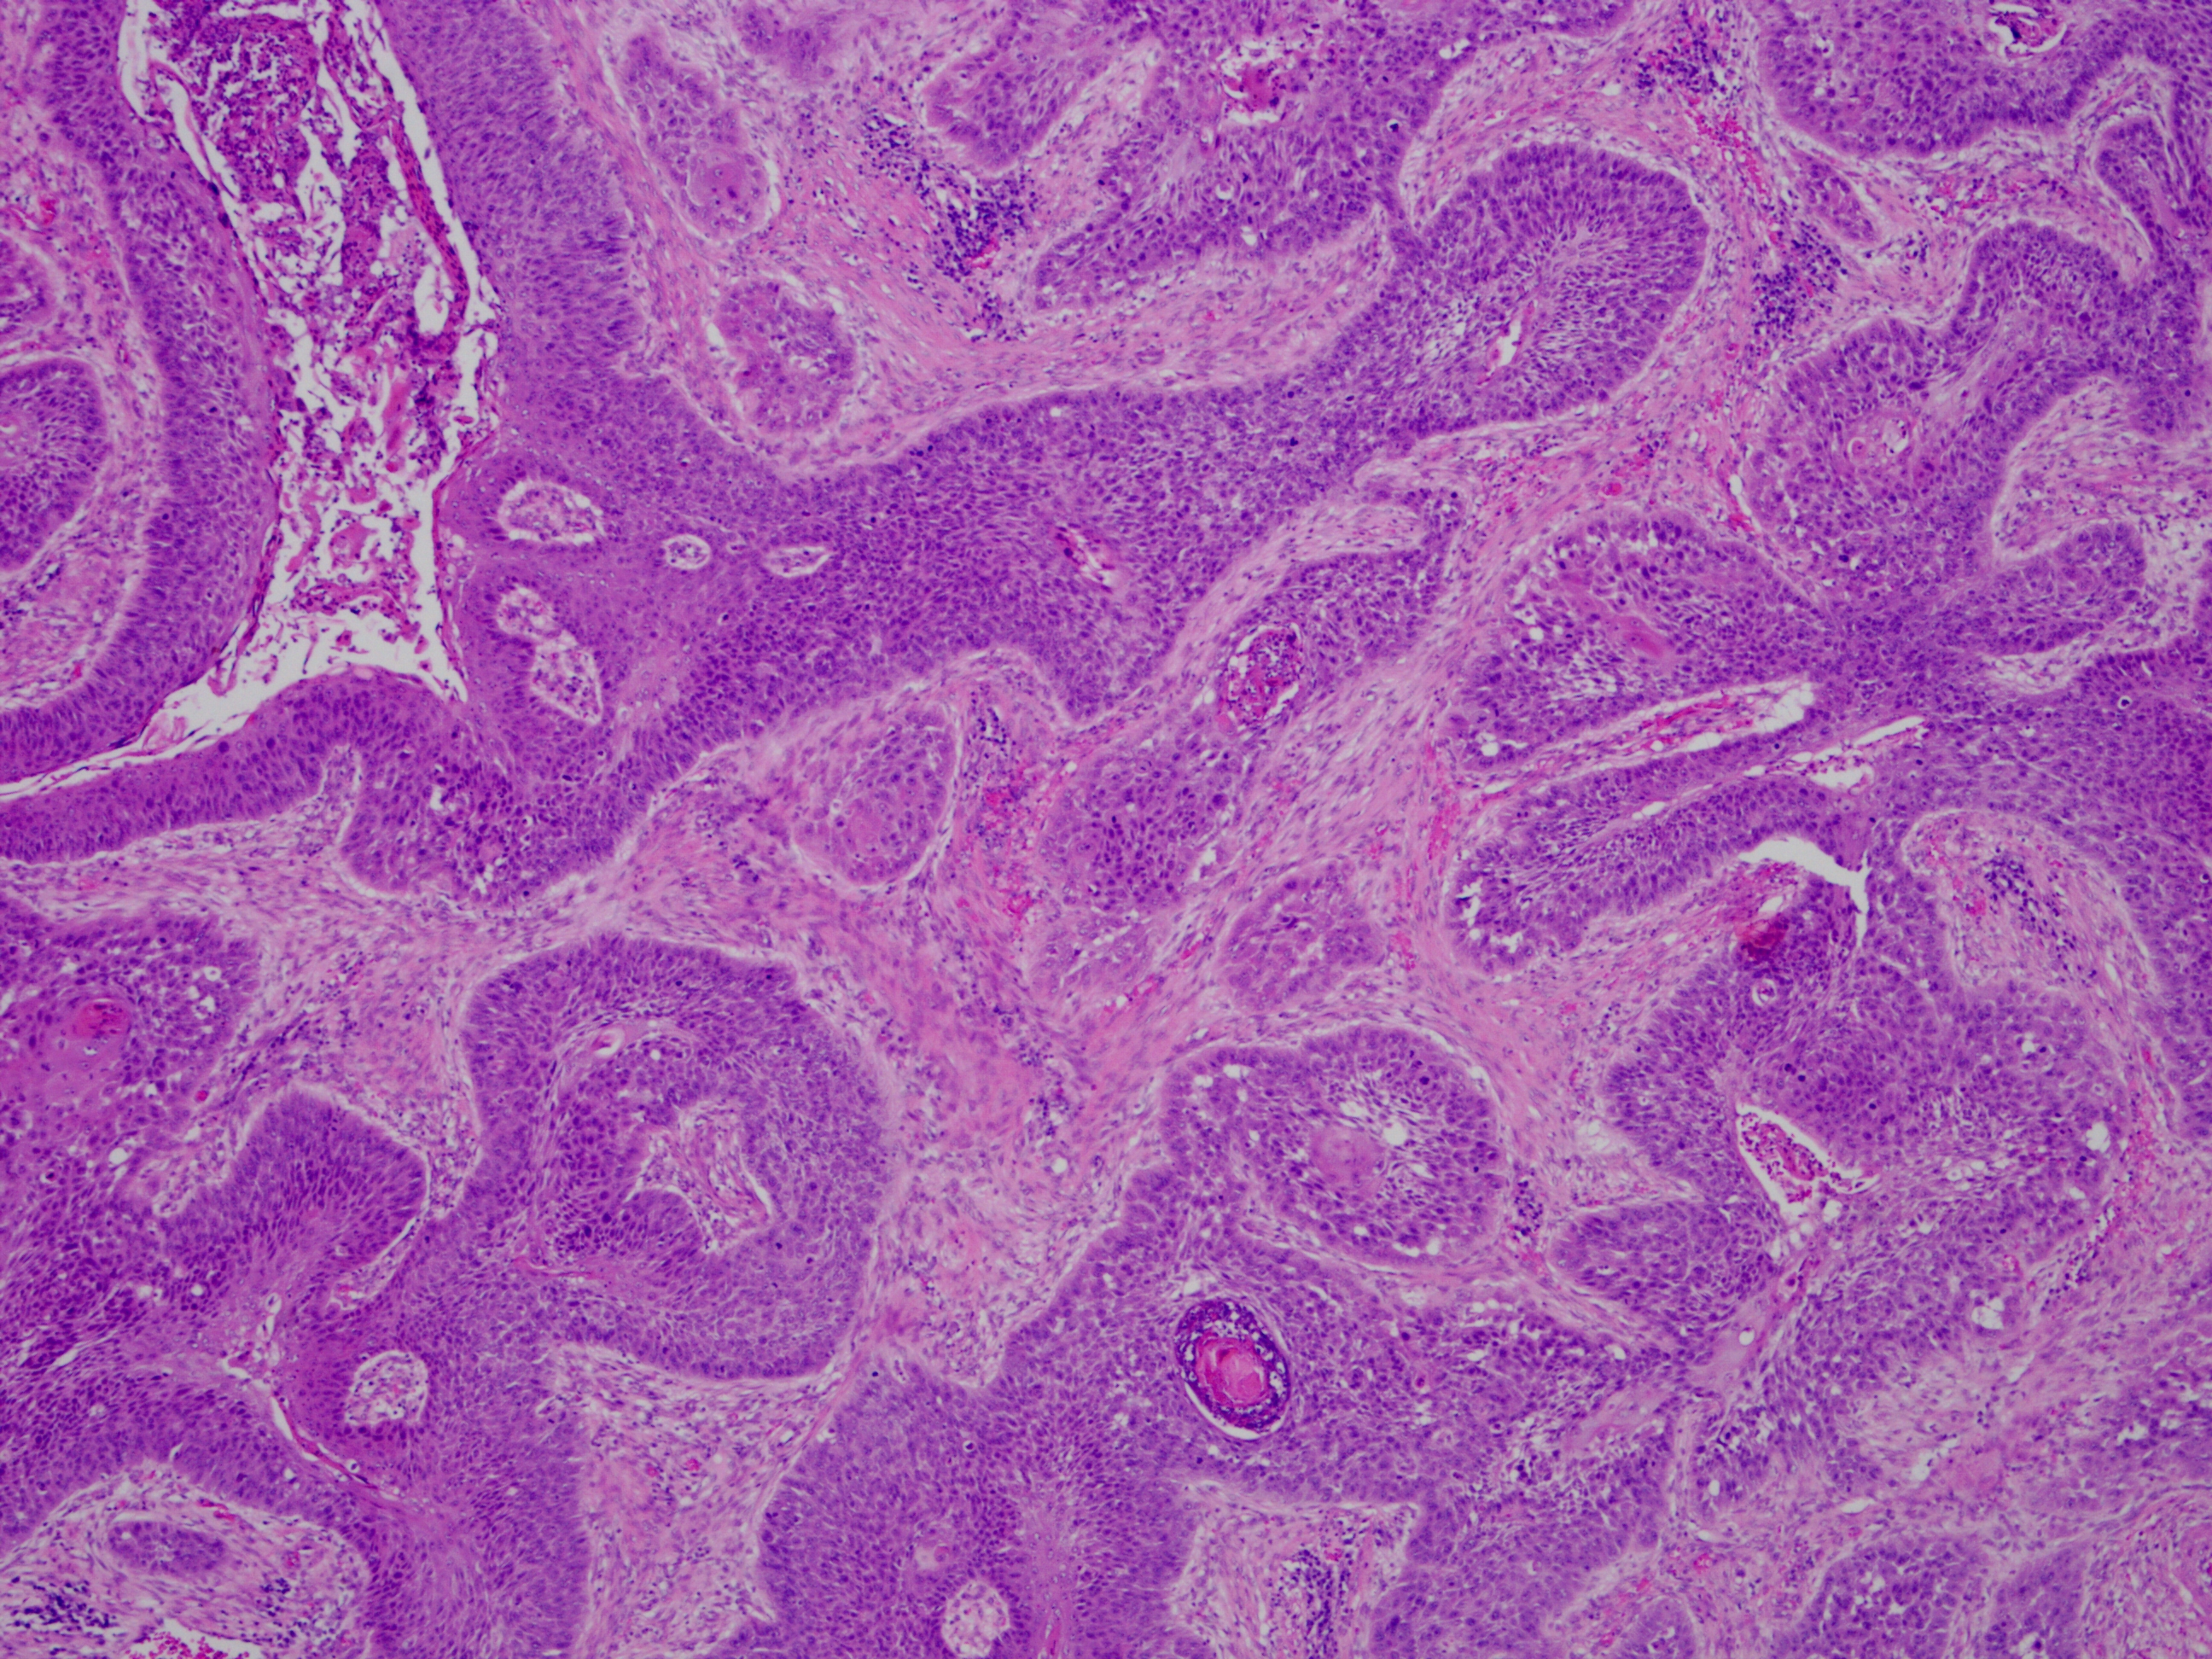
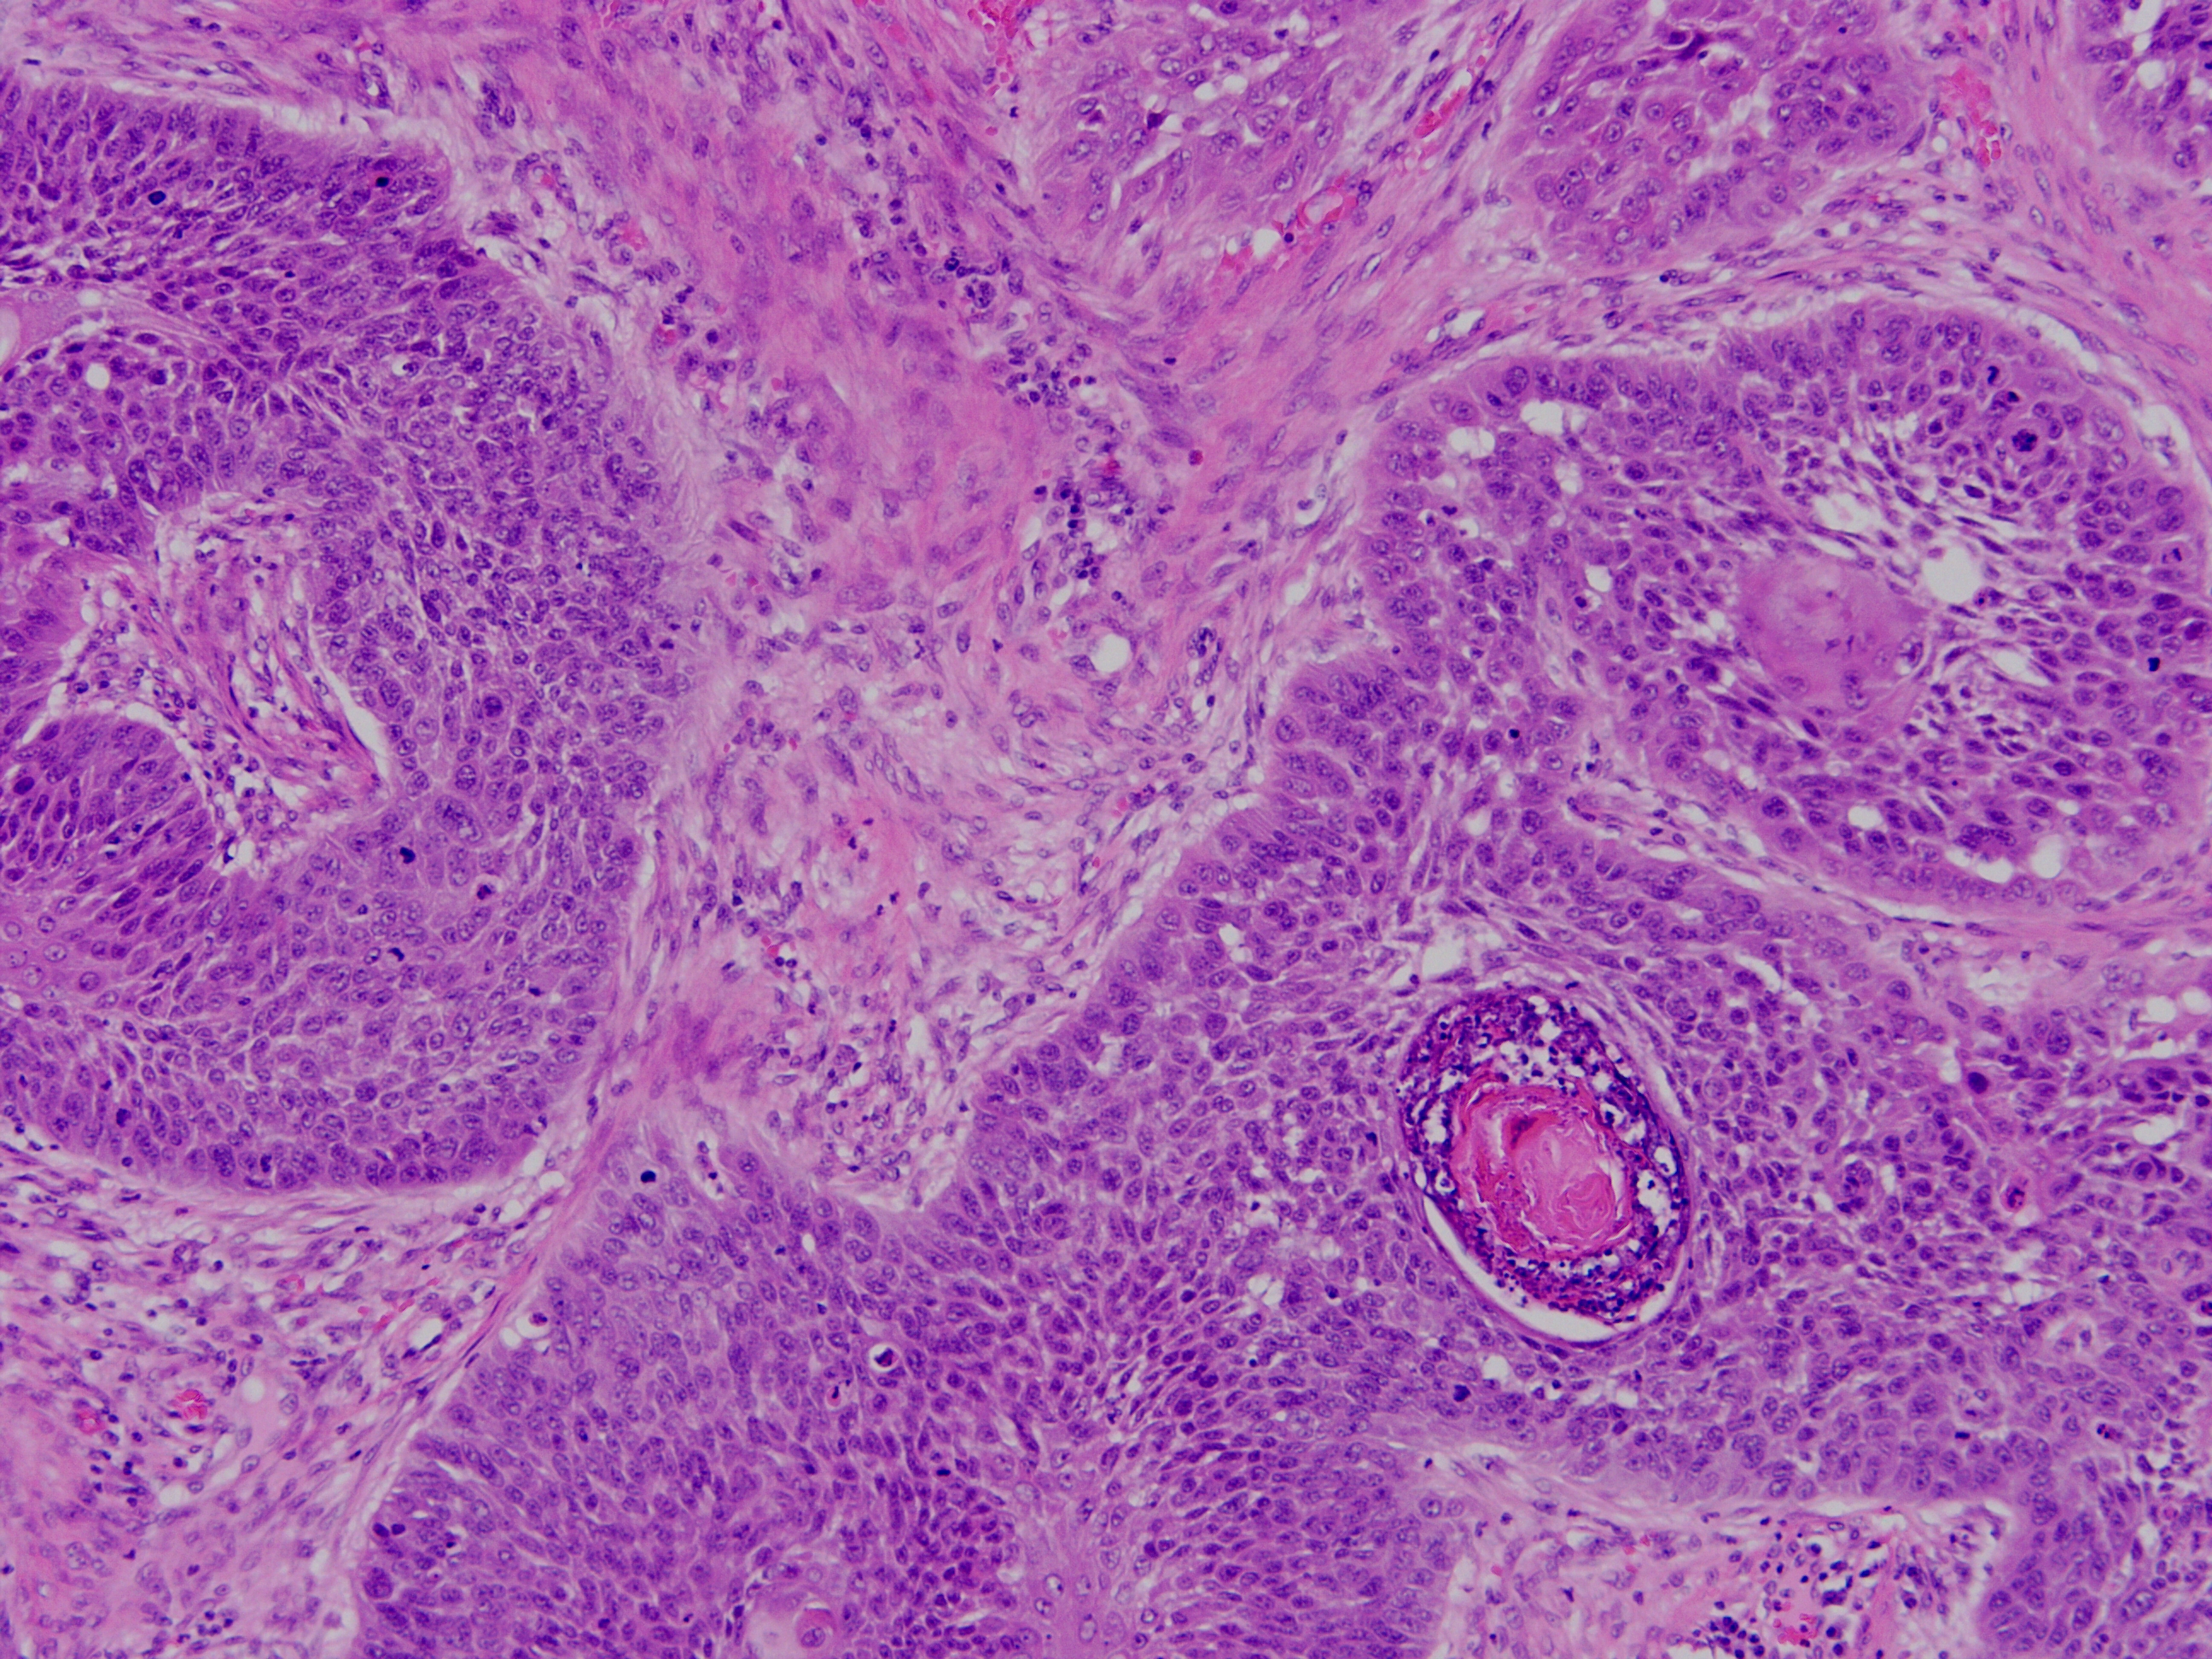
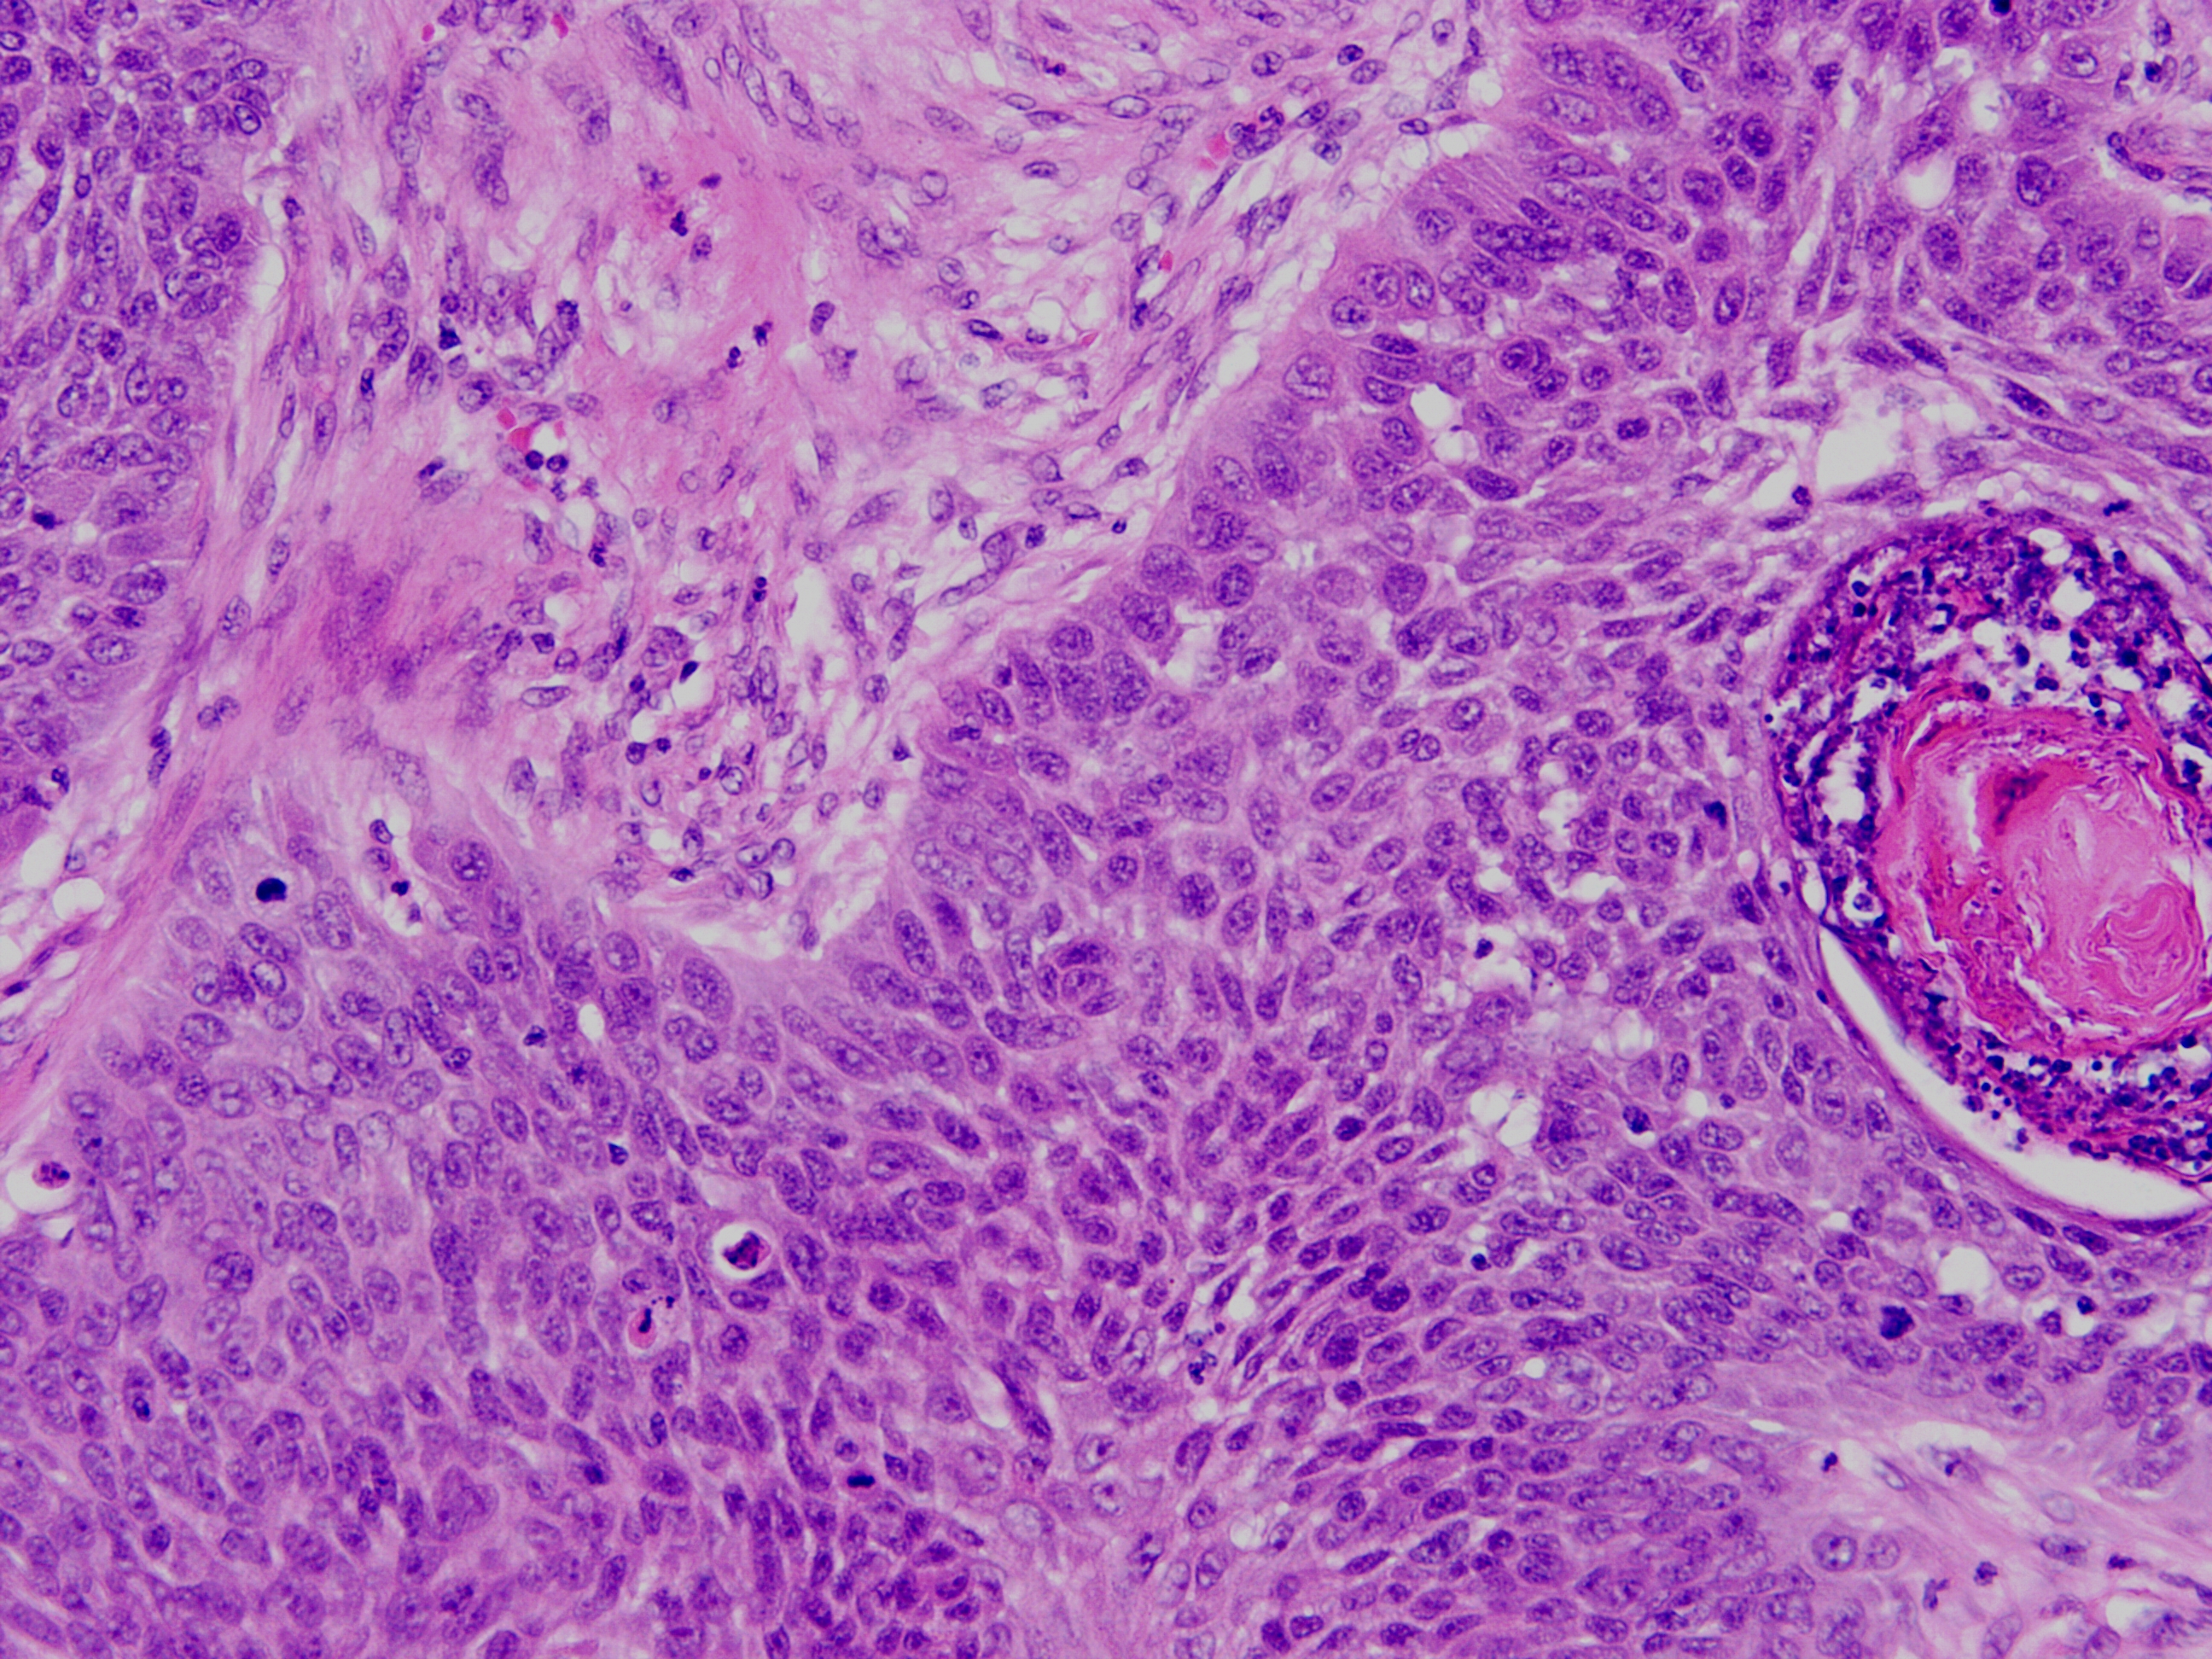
Light microscopy, hematoxylin and eosin stain, tissue from the tongue. In view is the center of the lesion at total magnifications of 40×, 100× and 200×, in that order.
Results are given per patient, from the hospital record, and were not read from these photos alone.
The recorded diagnosis is moderately differentiated oral squamous cell carcinoma. The record shows no vascular invasion, perineural invasion (PNI) or metastasis to head and neck lymph nodes. The surgical margin was recorded as clear of tumor.